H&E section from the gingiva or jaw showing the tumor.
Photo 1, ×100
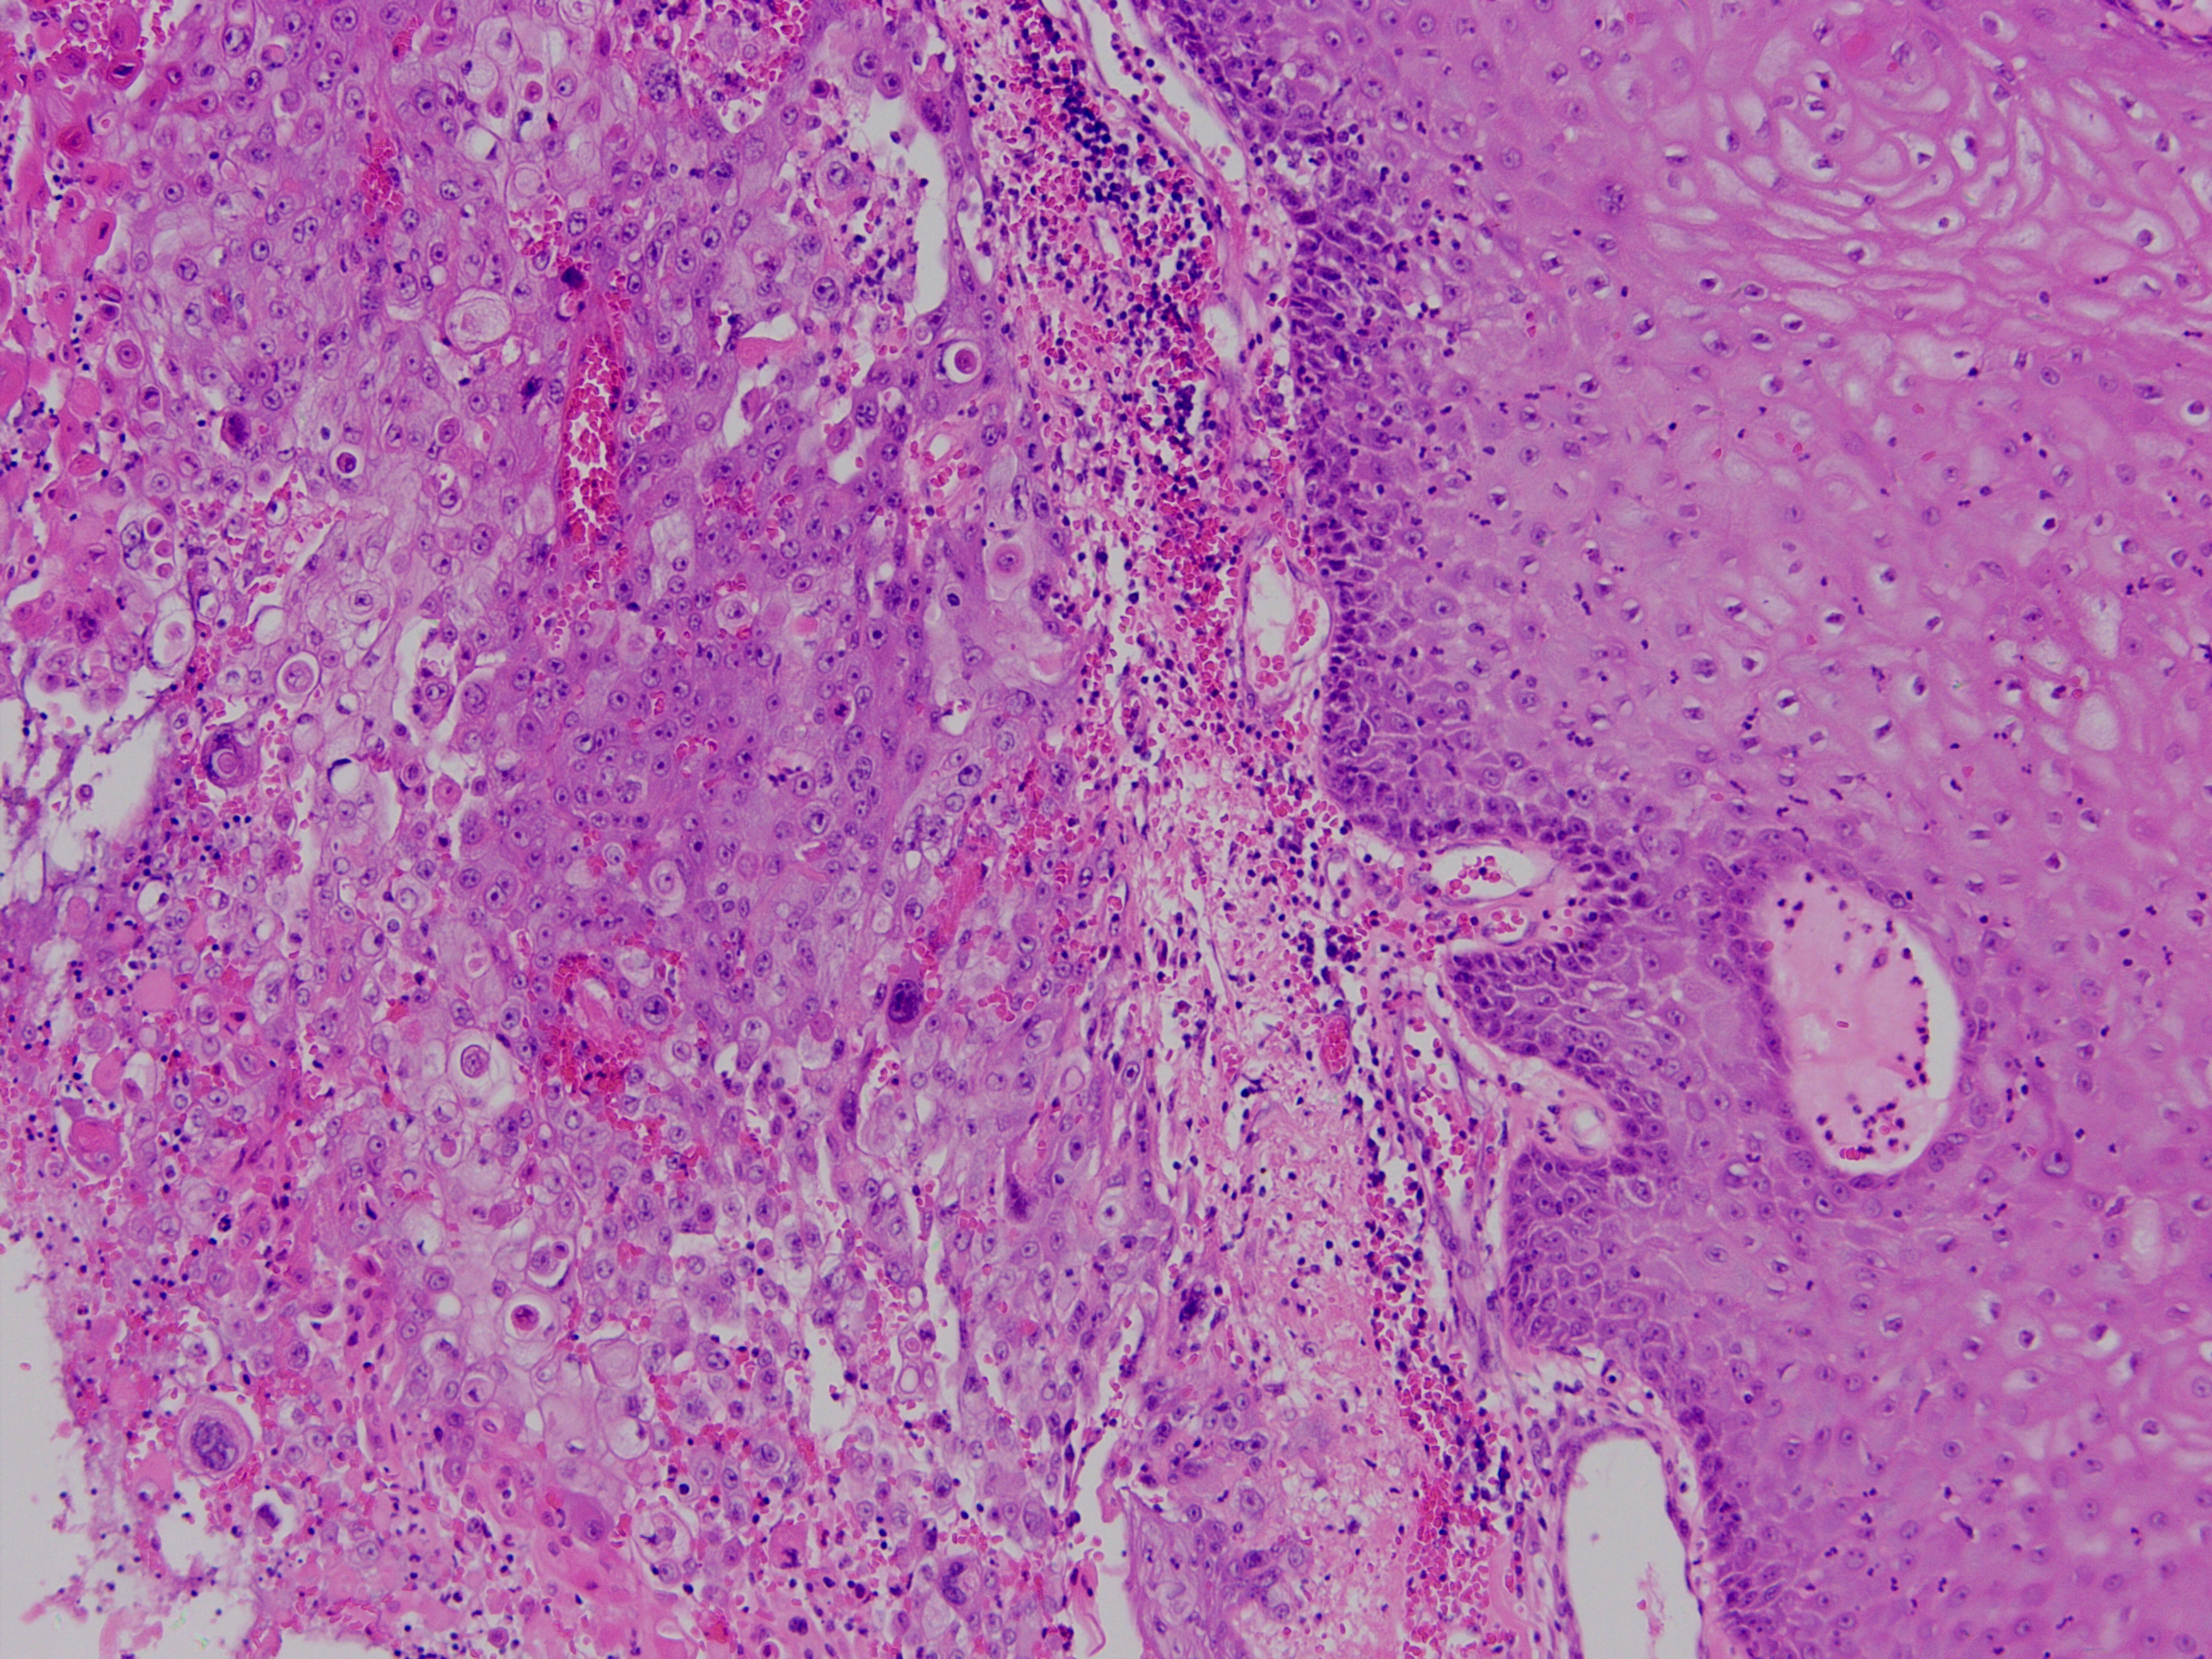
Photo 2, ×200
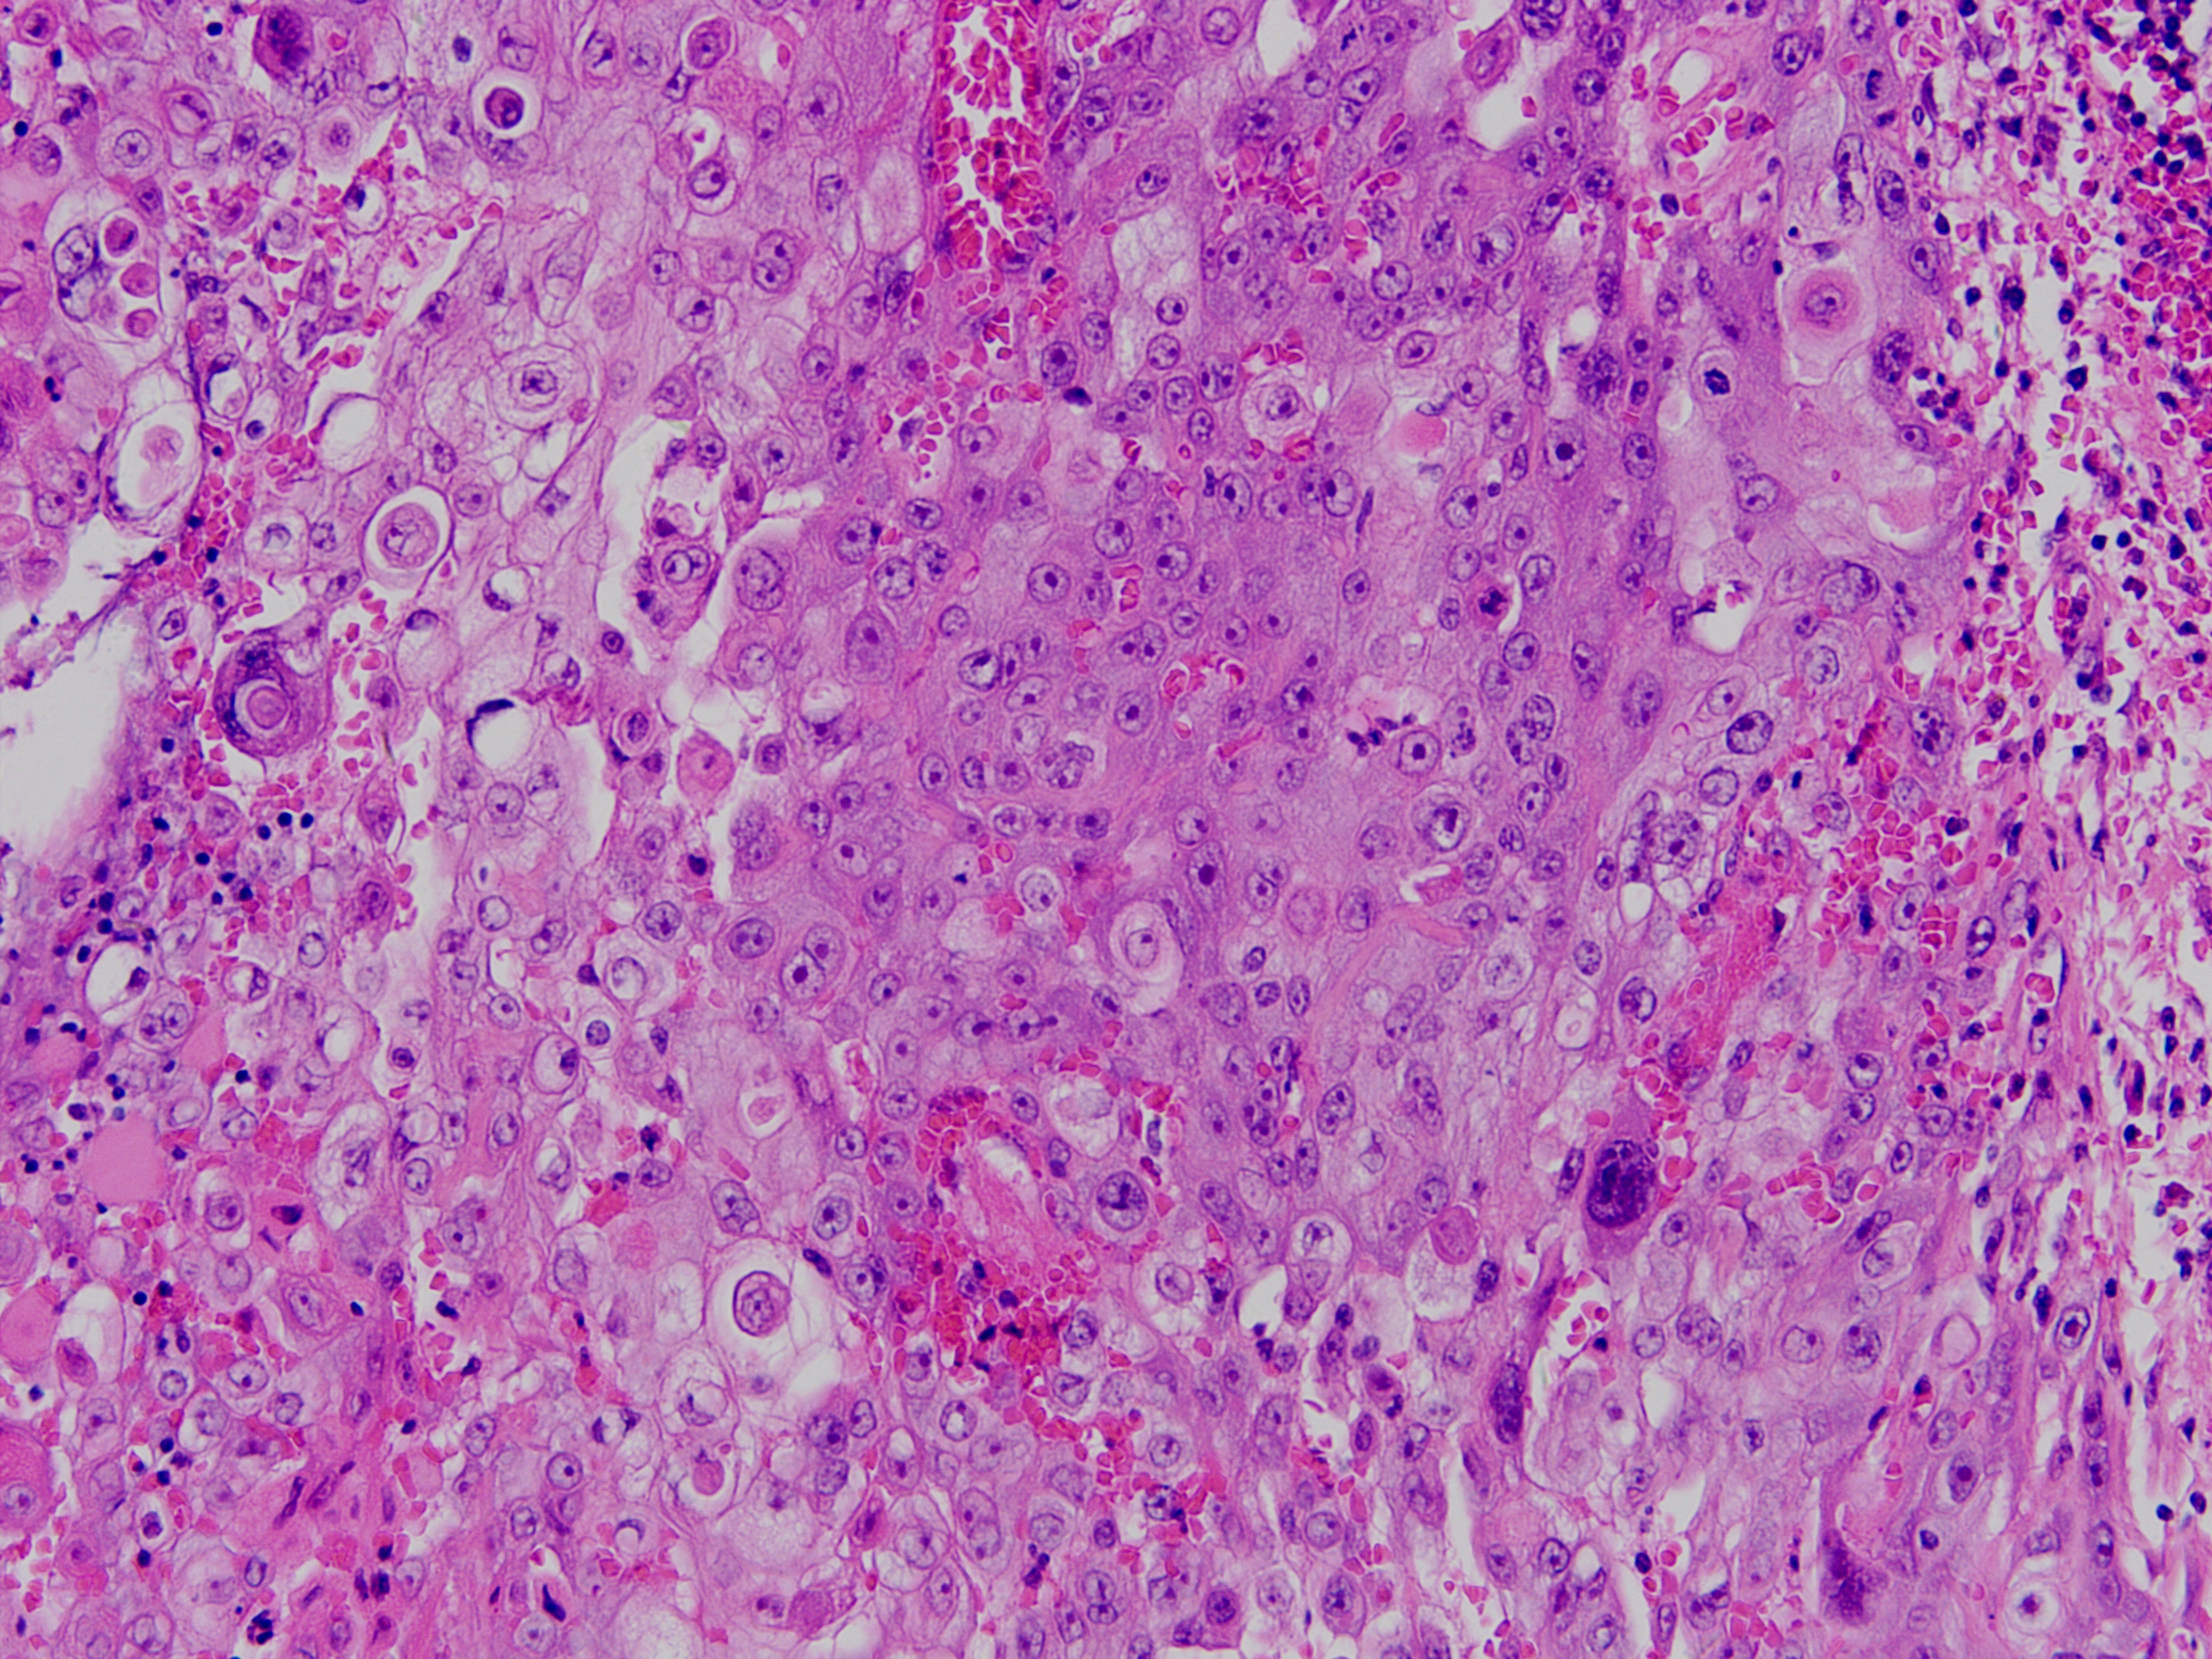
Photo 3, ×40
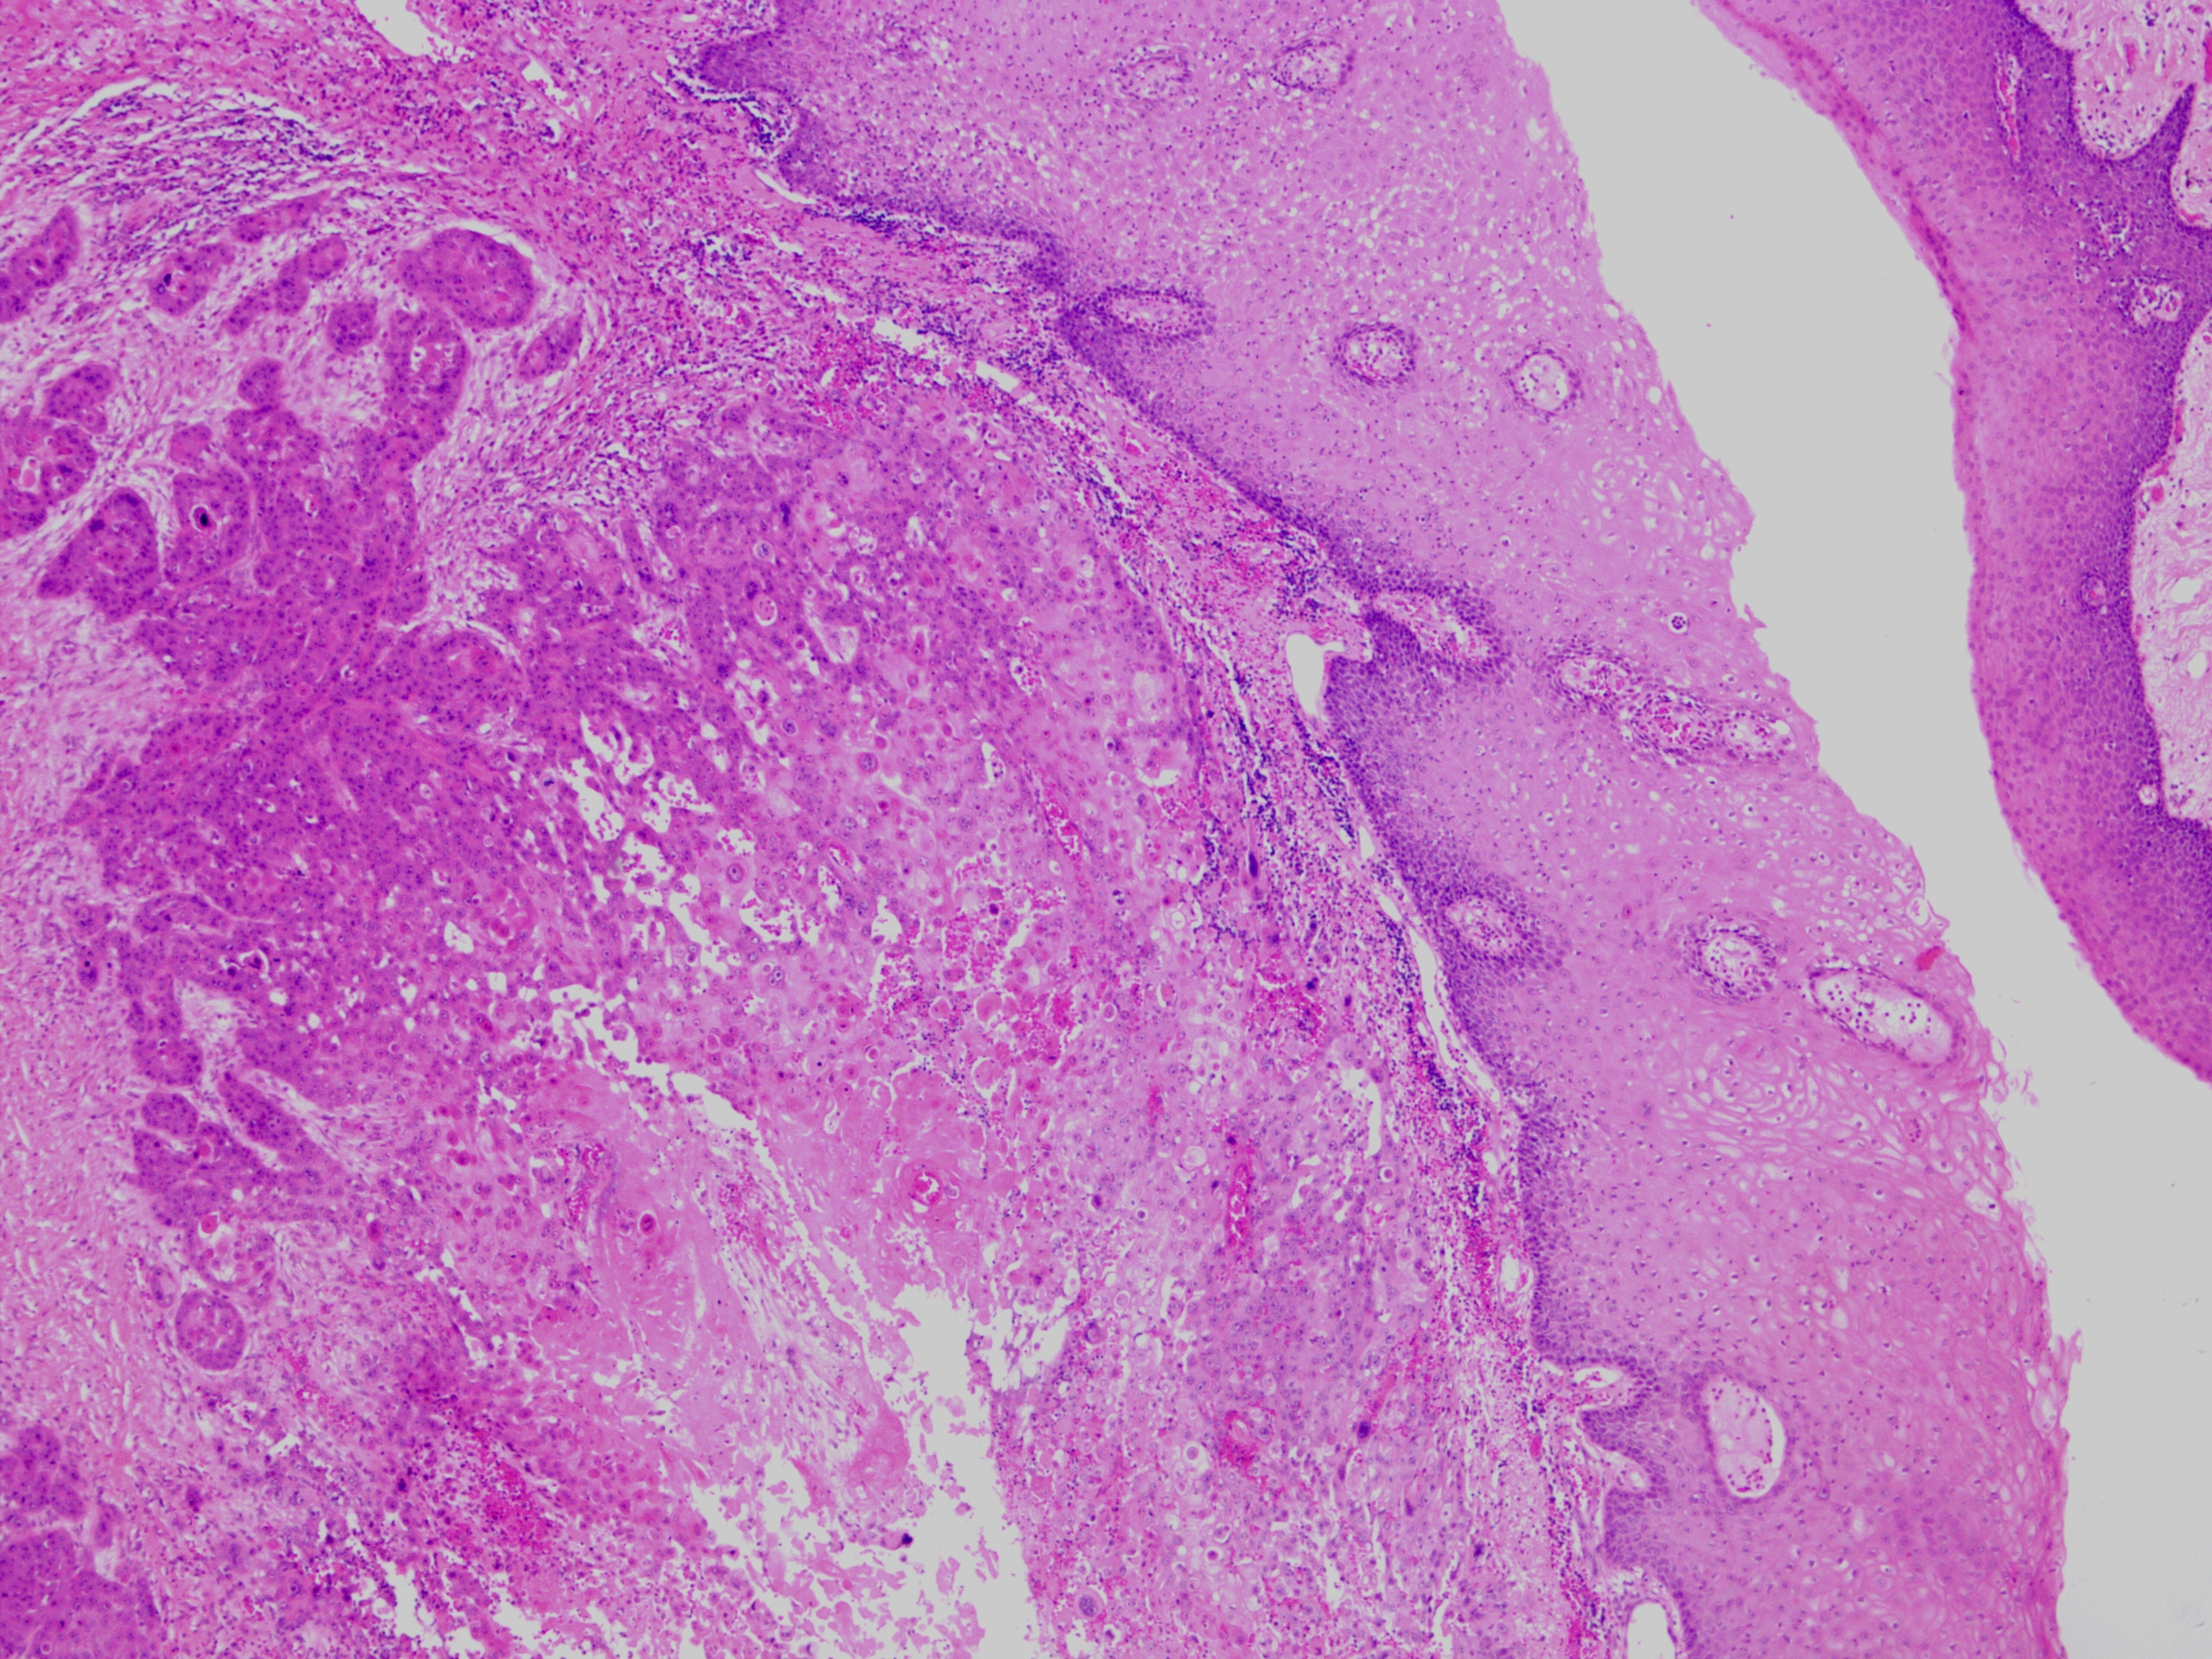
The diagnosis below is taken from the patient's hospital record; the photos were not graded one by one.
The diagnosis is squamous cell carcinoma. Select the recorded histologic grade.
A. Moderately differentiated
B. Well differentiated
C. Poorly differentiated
Answer: B. Well differentiated.